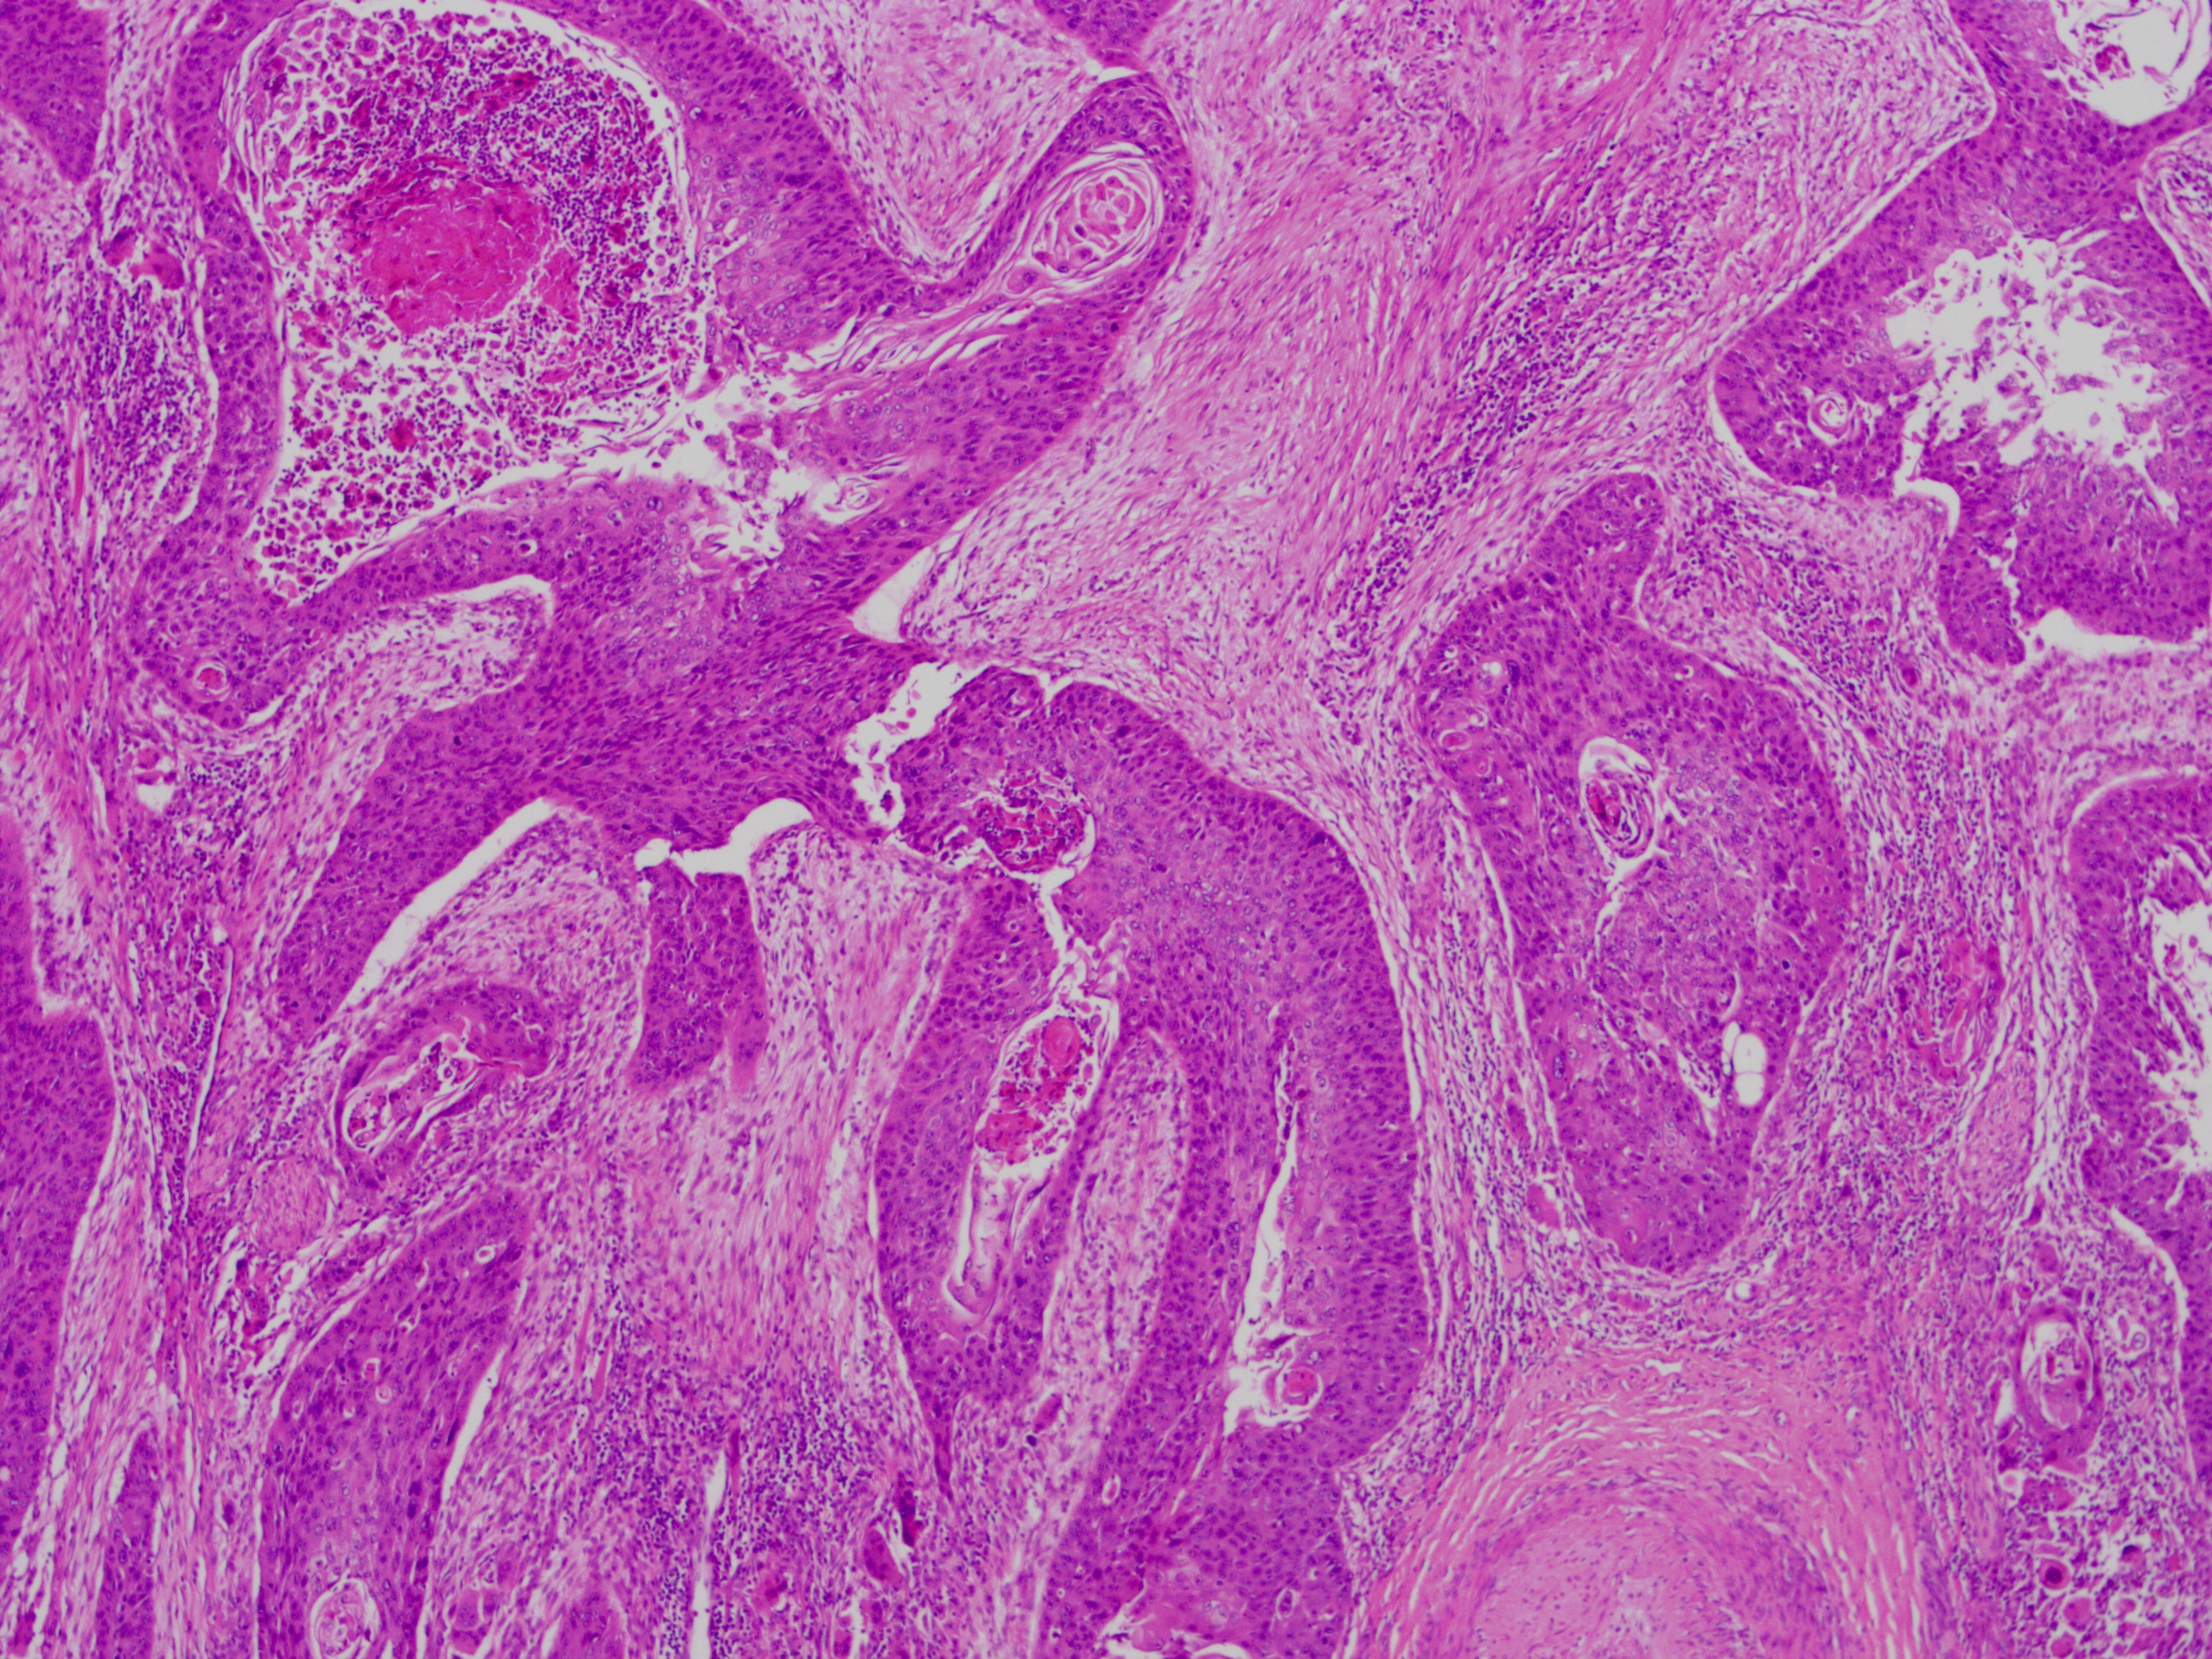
Image 1: H&E stain, ×40.
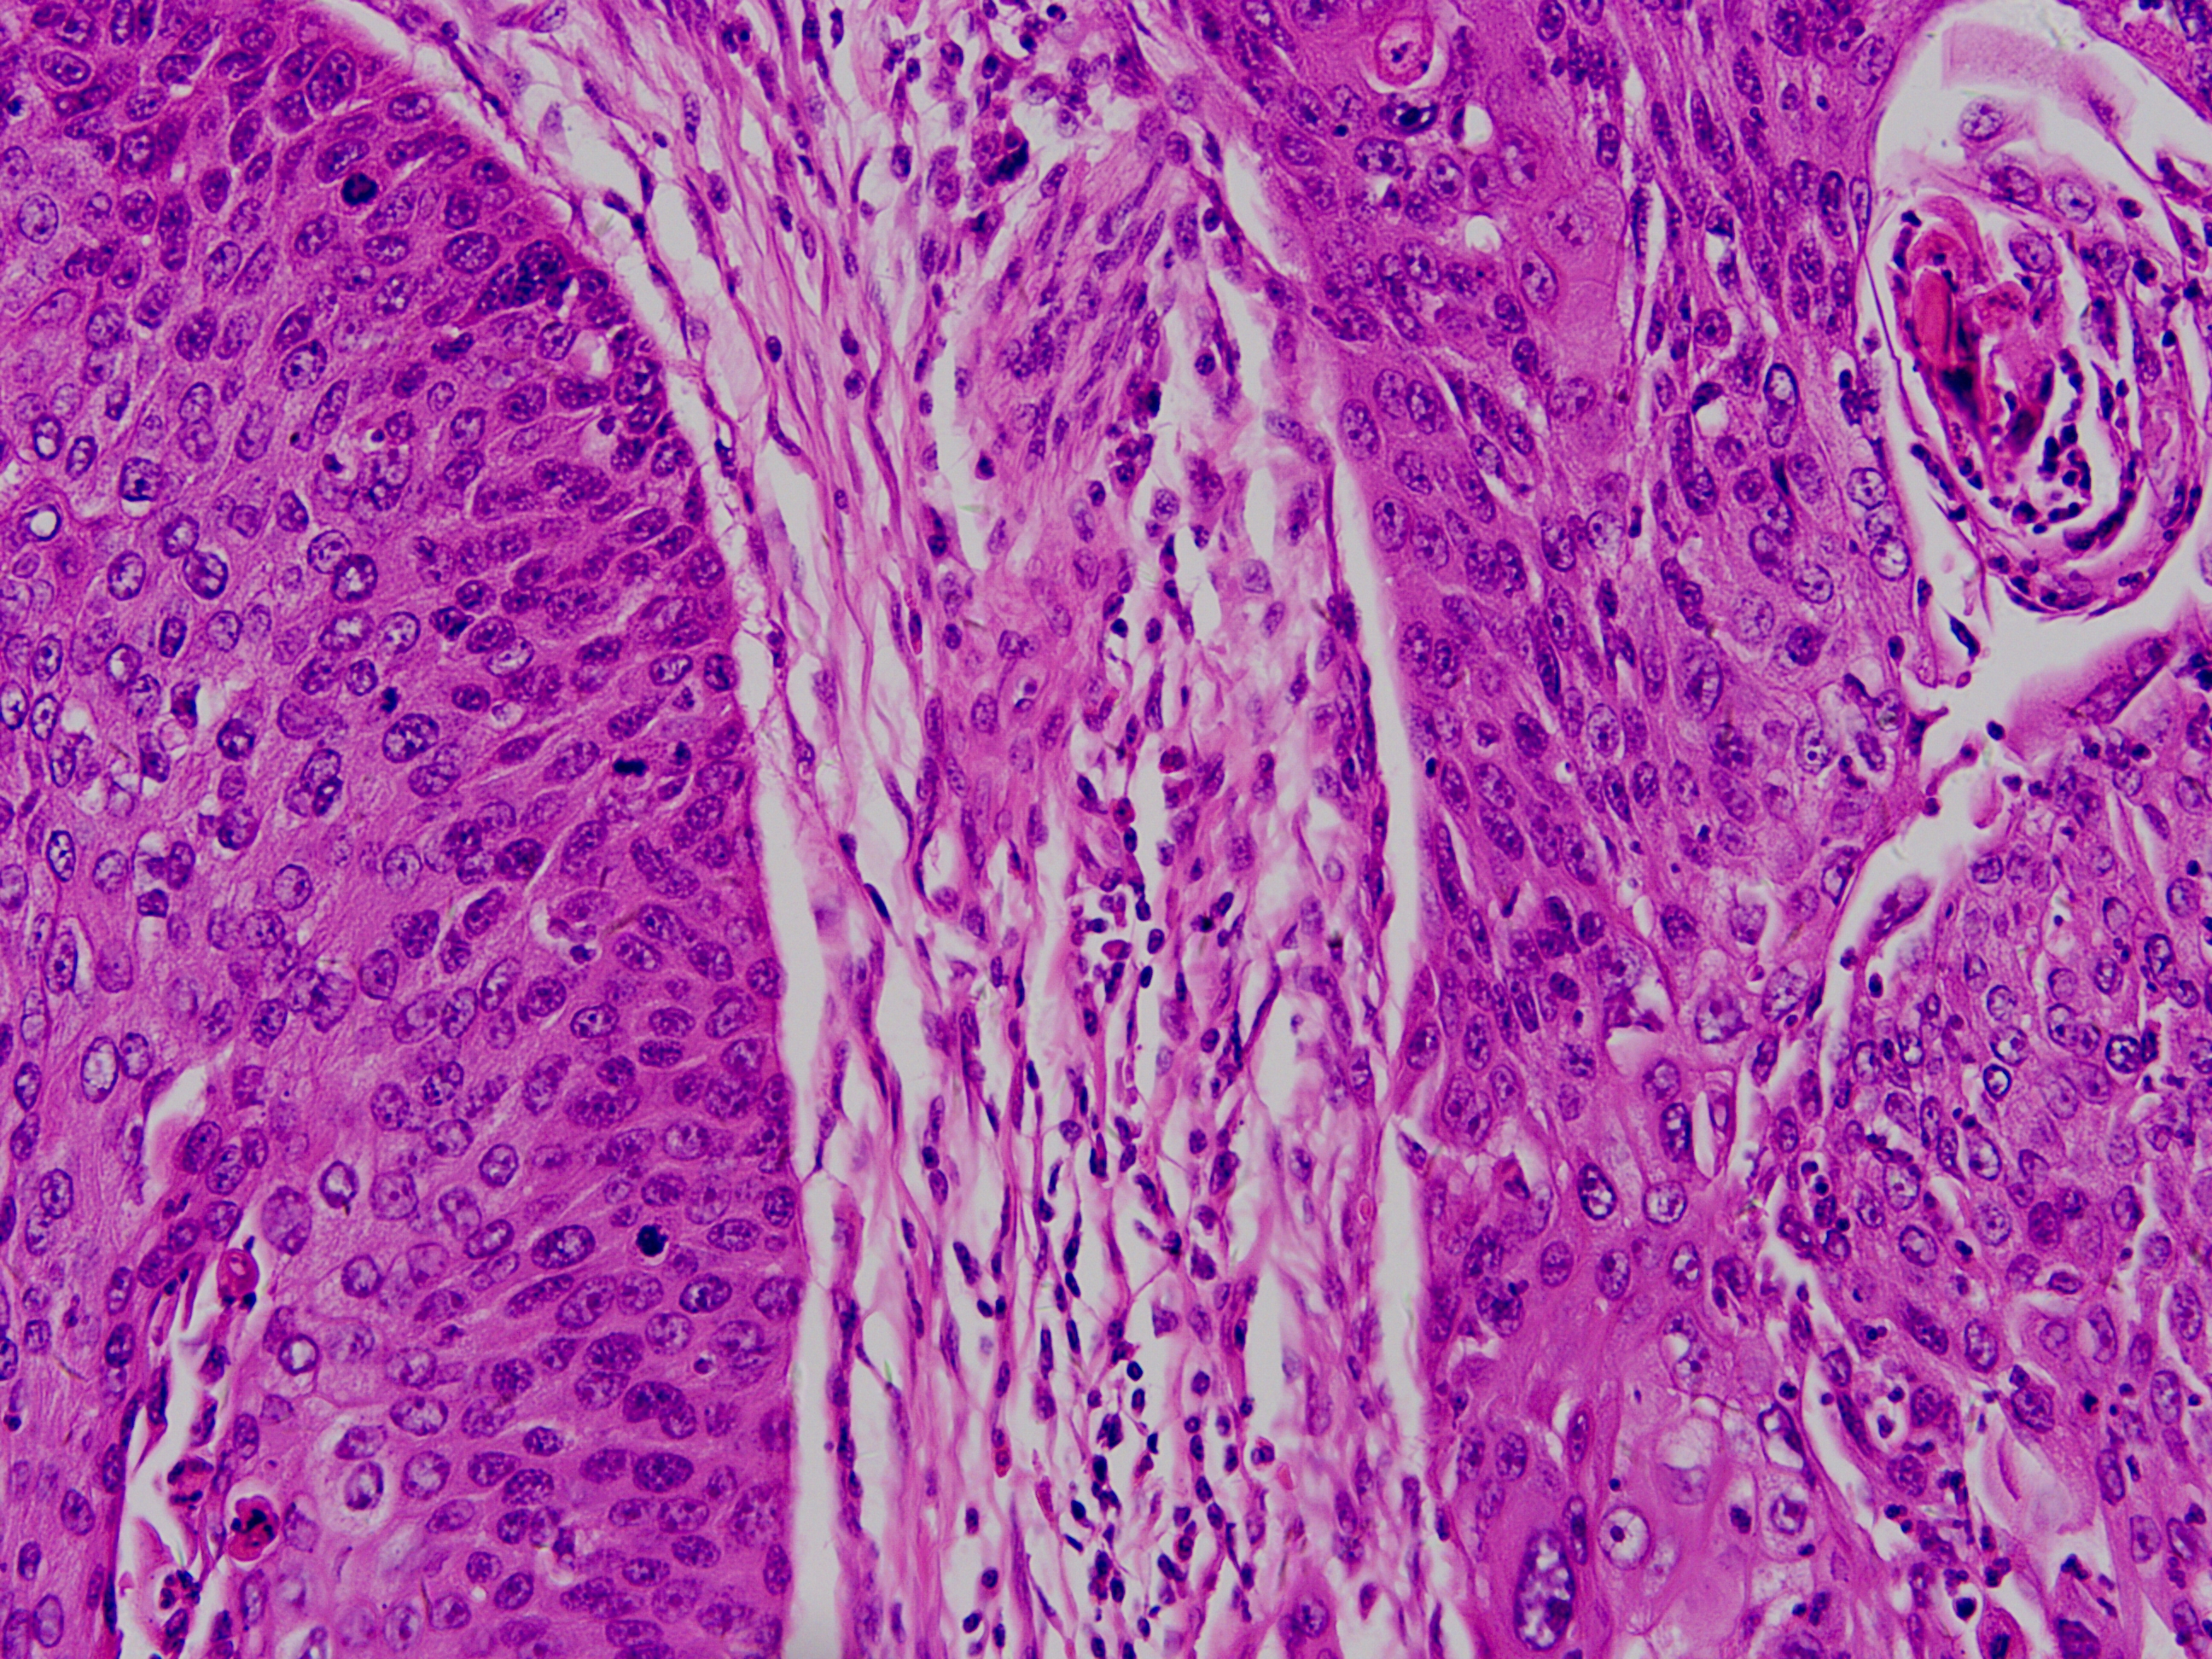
Image 2: H&E stain, ×200.
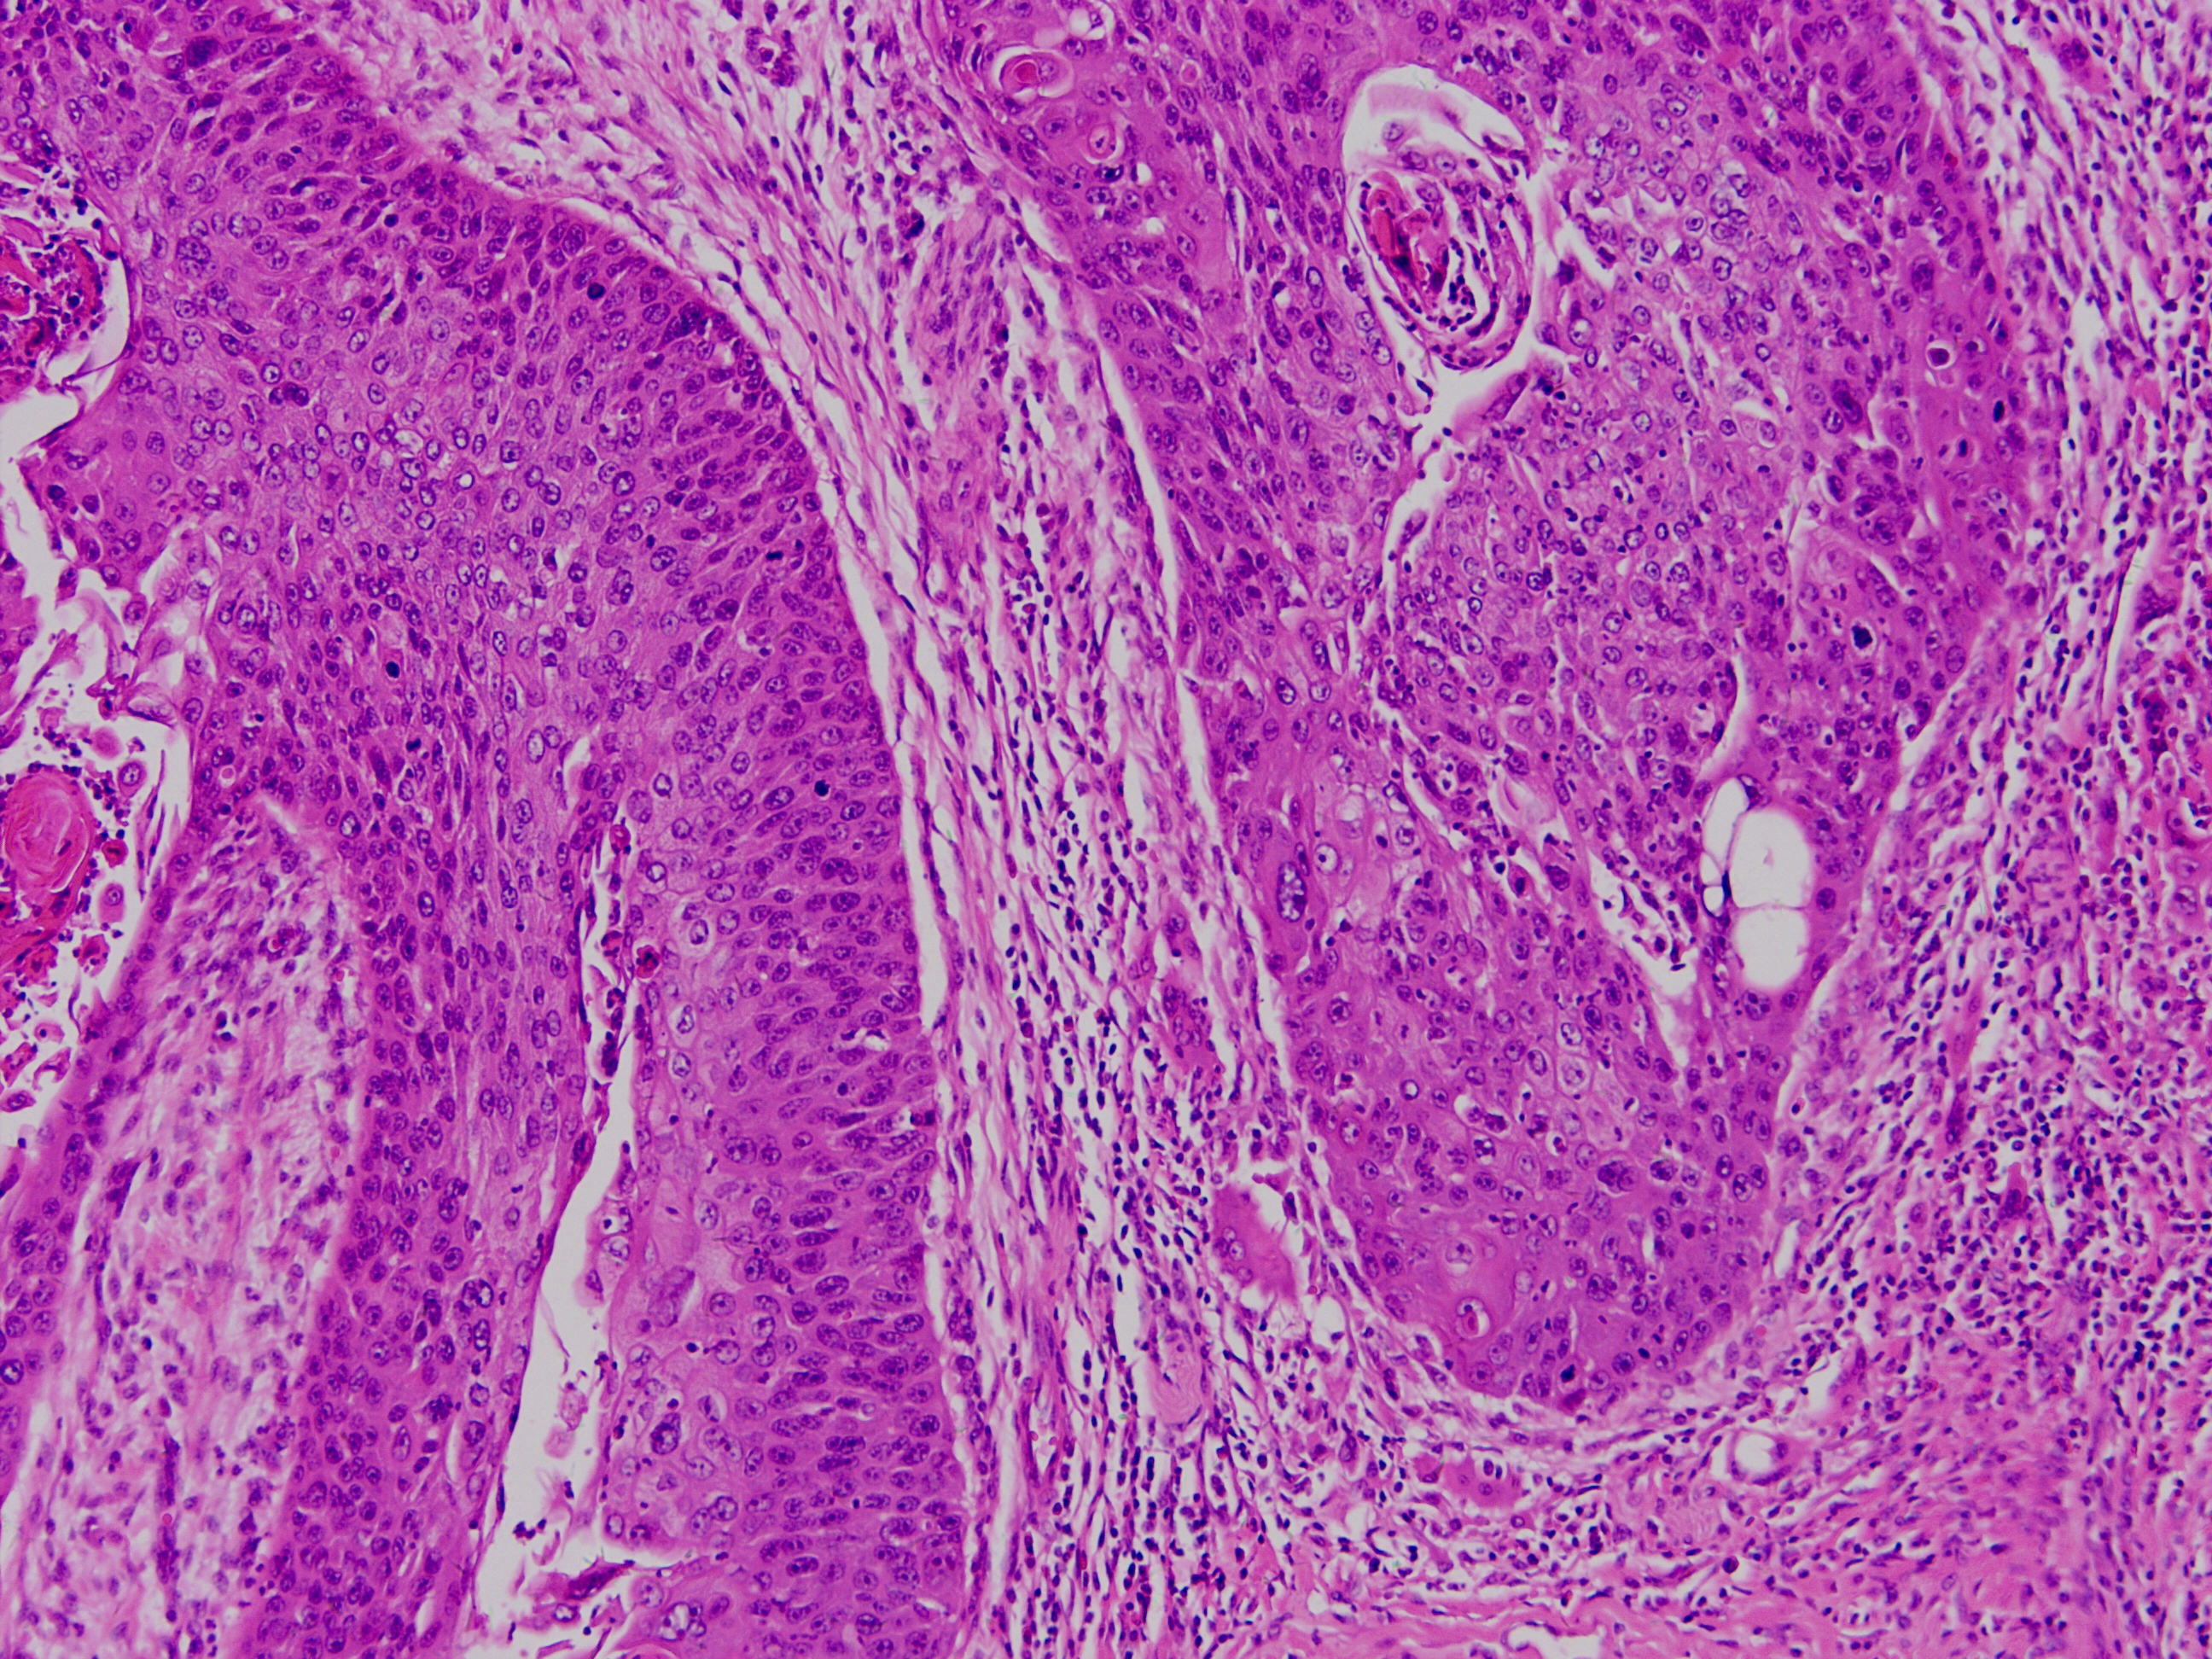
Image 3: H&E stain, ×100.
Histology of a lesion of the floor of the mouth (H&E). The pathologist photographed the core of the tumor.
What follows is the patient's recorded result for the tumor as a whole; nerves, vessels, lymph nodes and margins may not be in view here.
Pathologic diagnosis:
Oral squamous cell carcinoma, moderately differentiated.
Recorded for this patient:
The patient's record lists metastasis to head and neck lymph nodes. The record does not list vascular invasion or perineural invasion (PNI). The record gives the resection margin as clear of tumor.